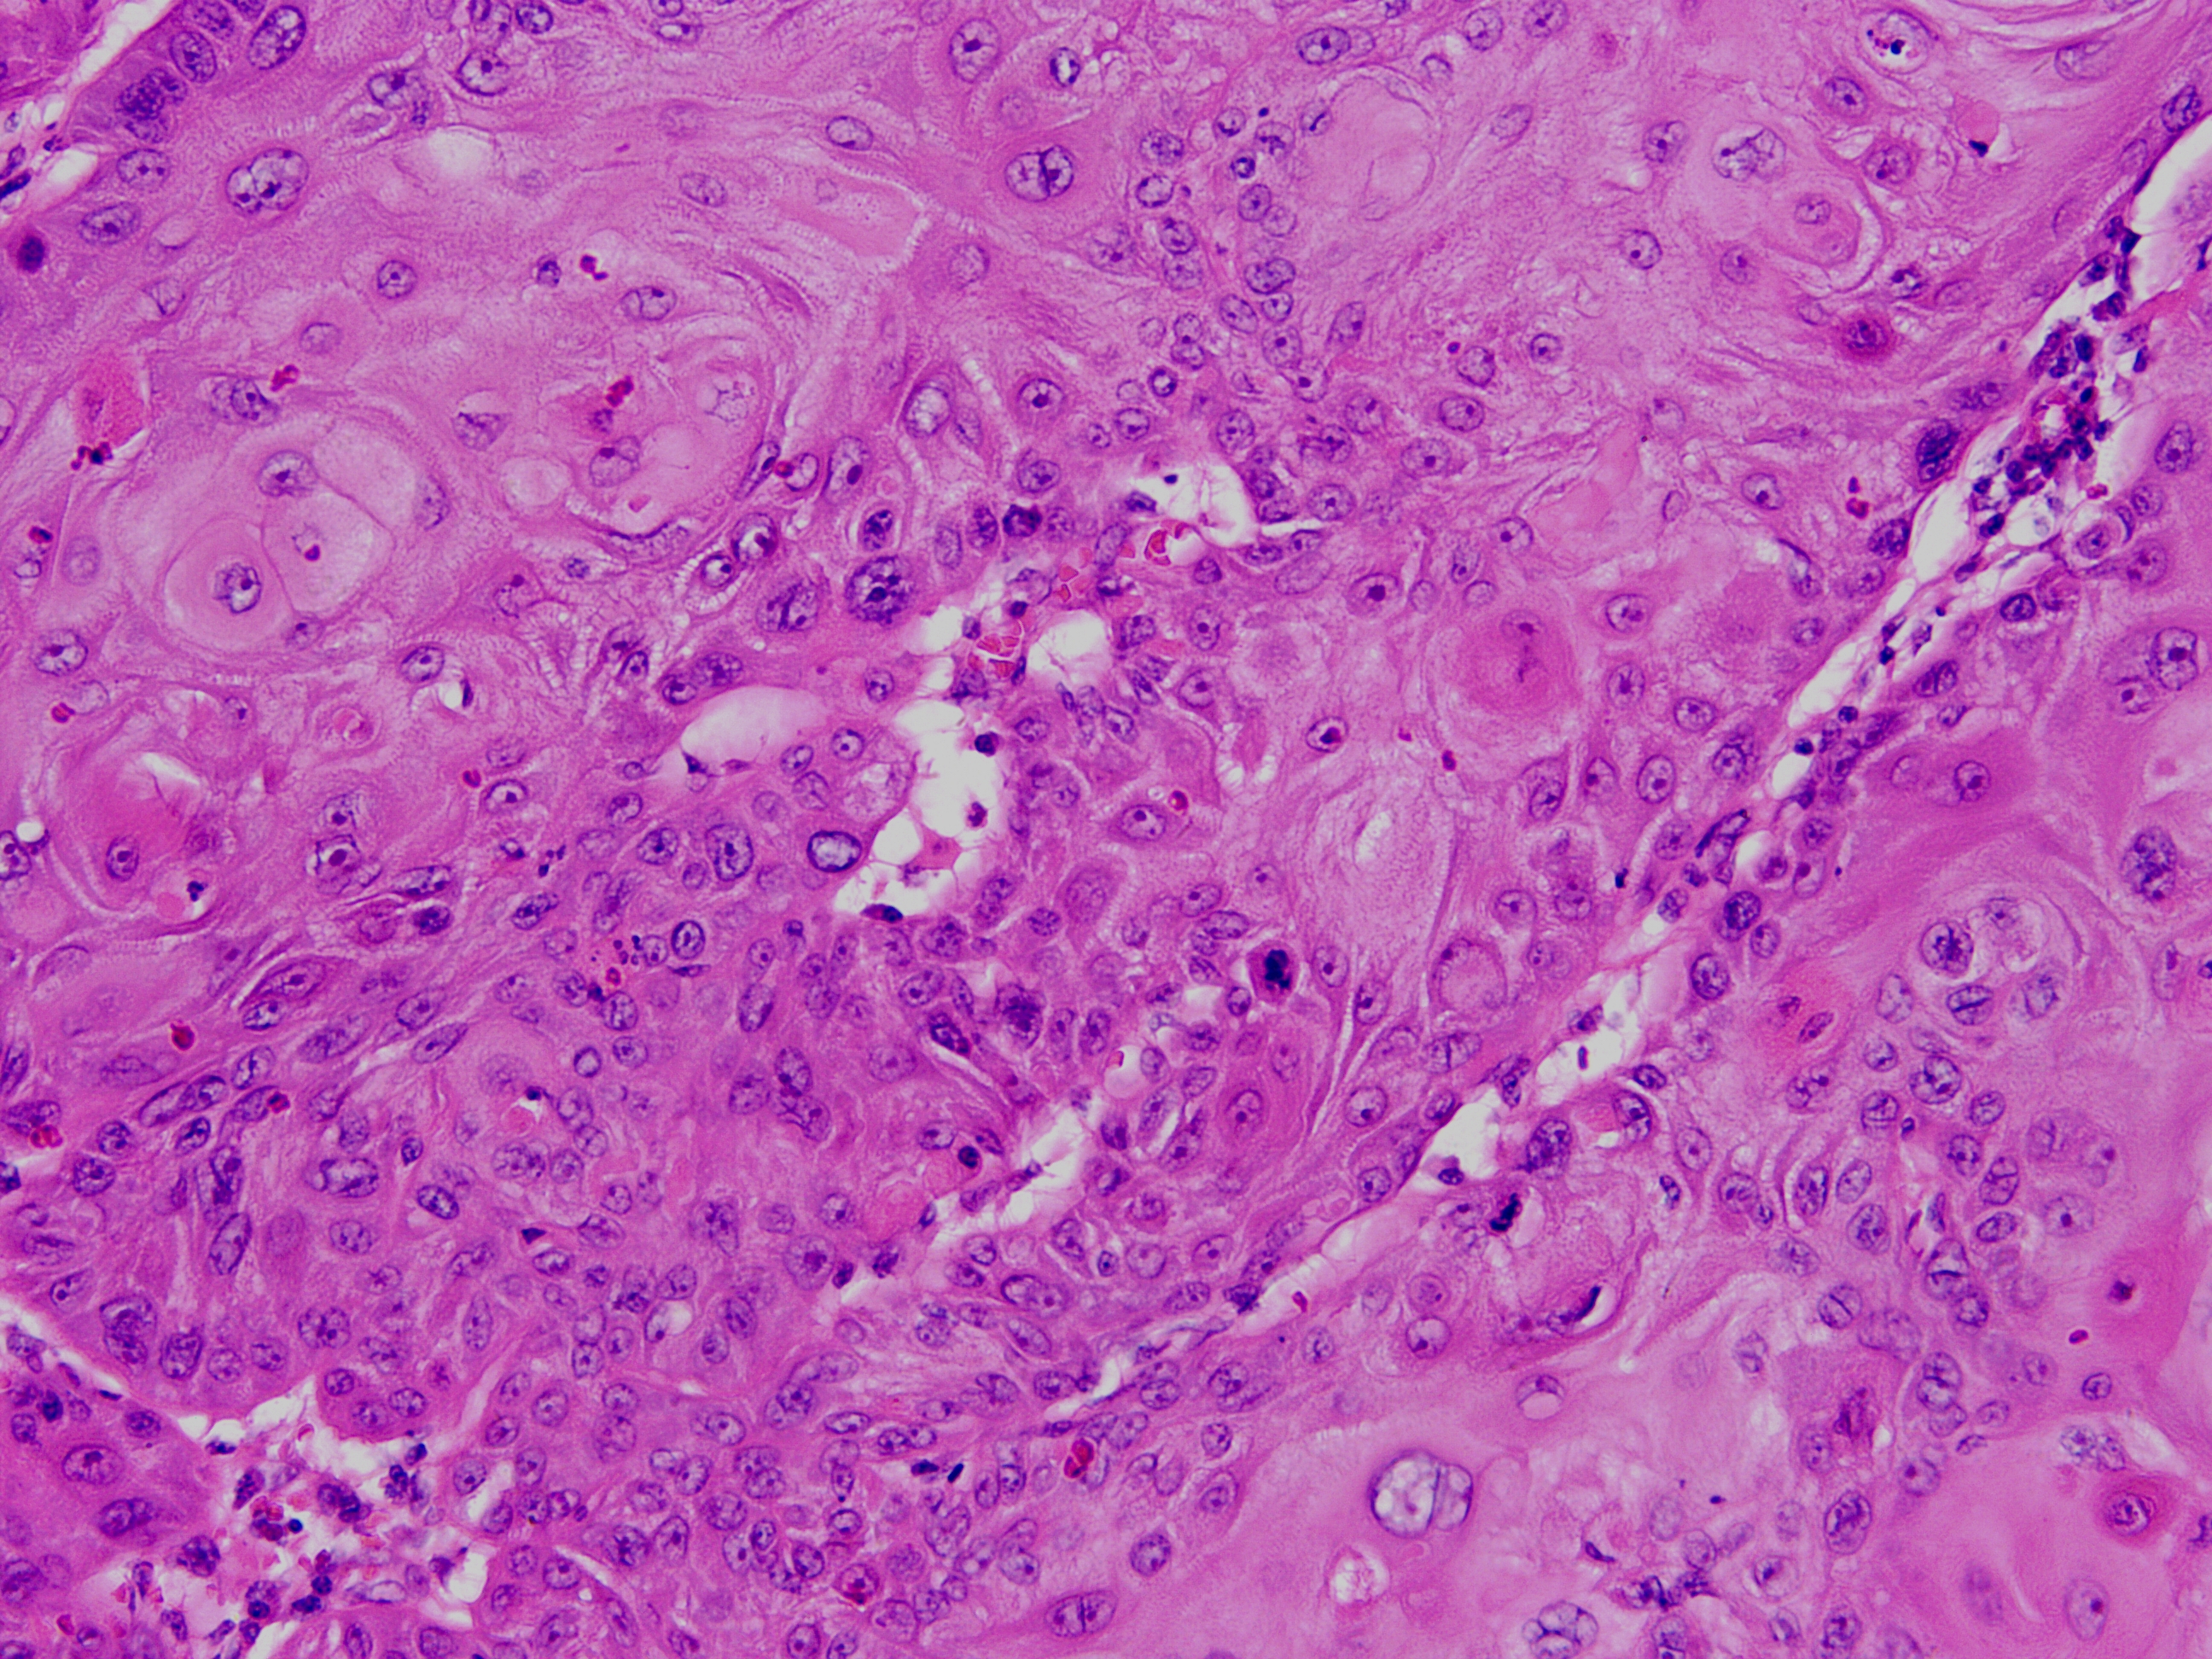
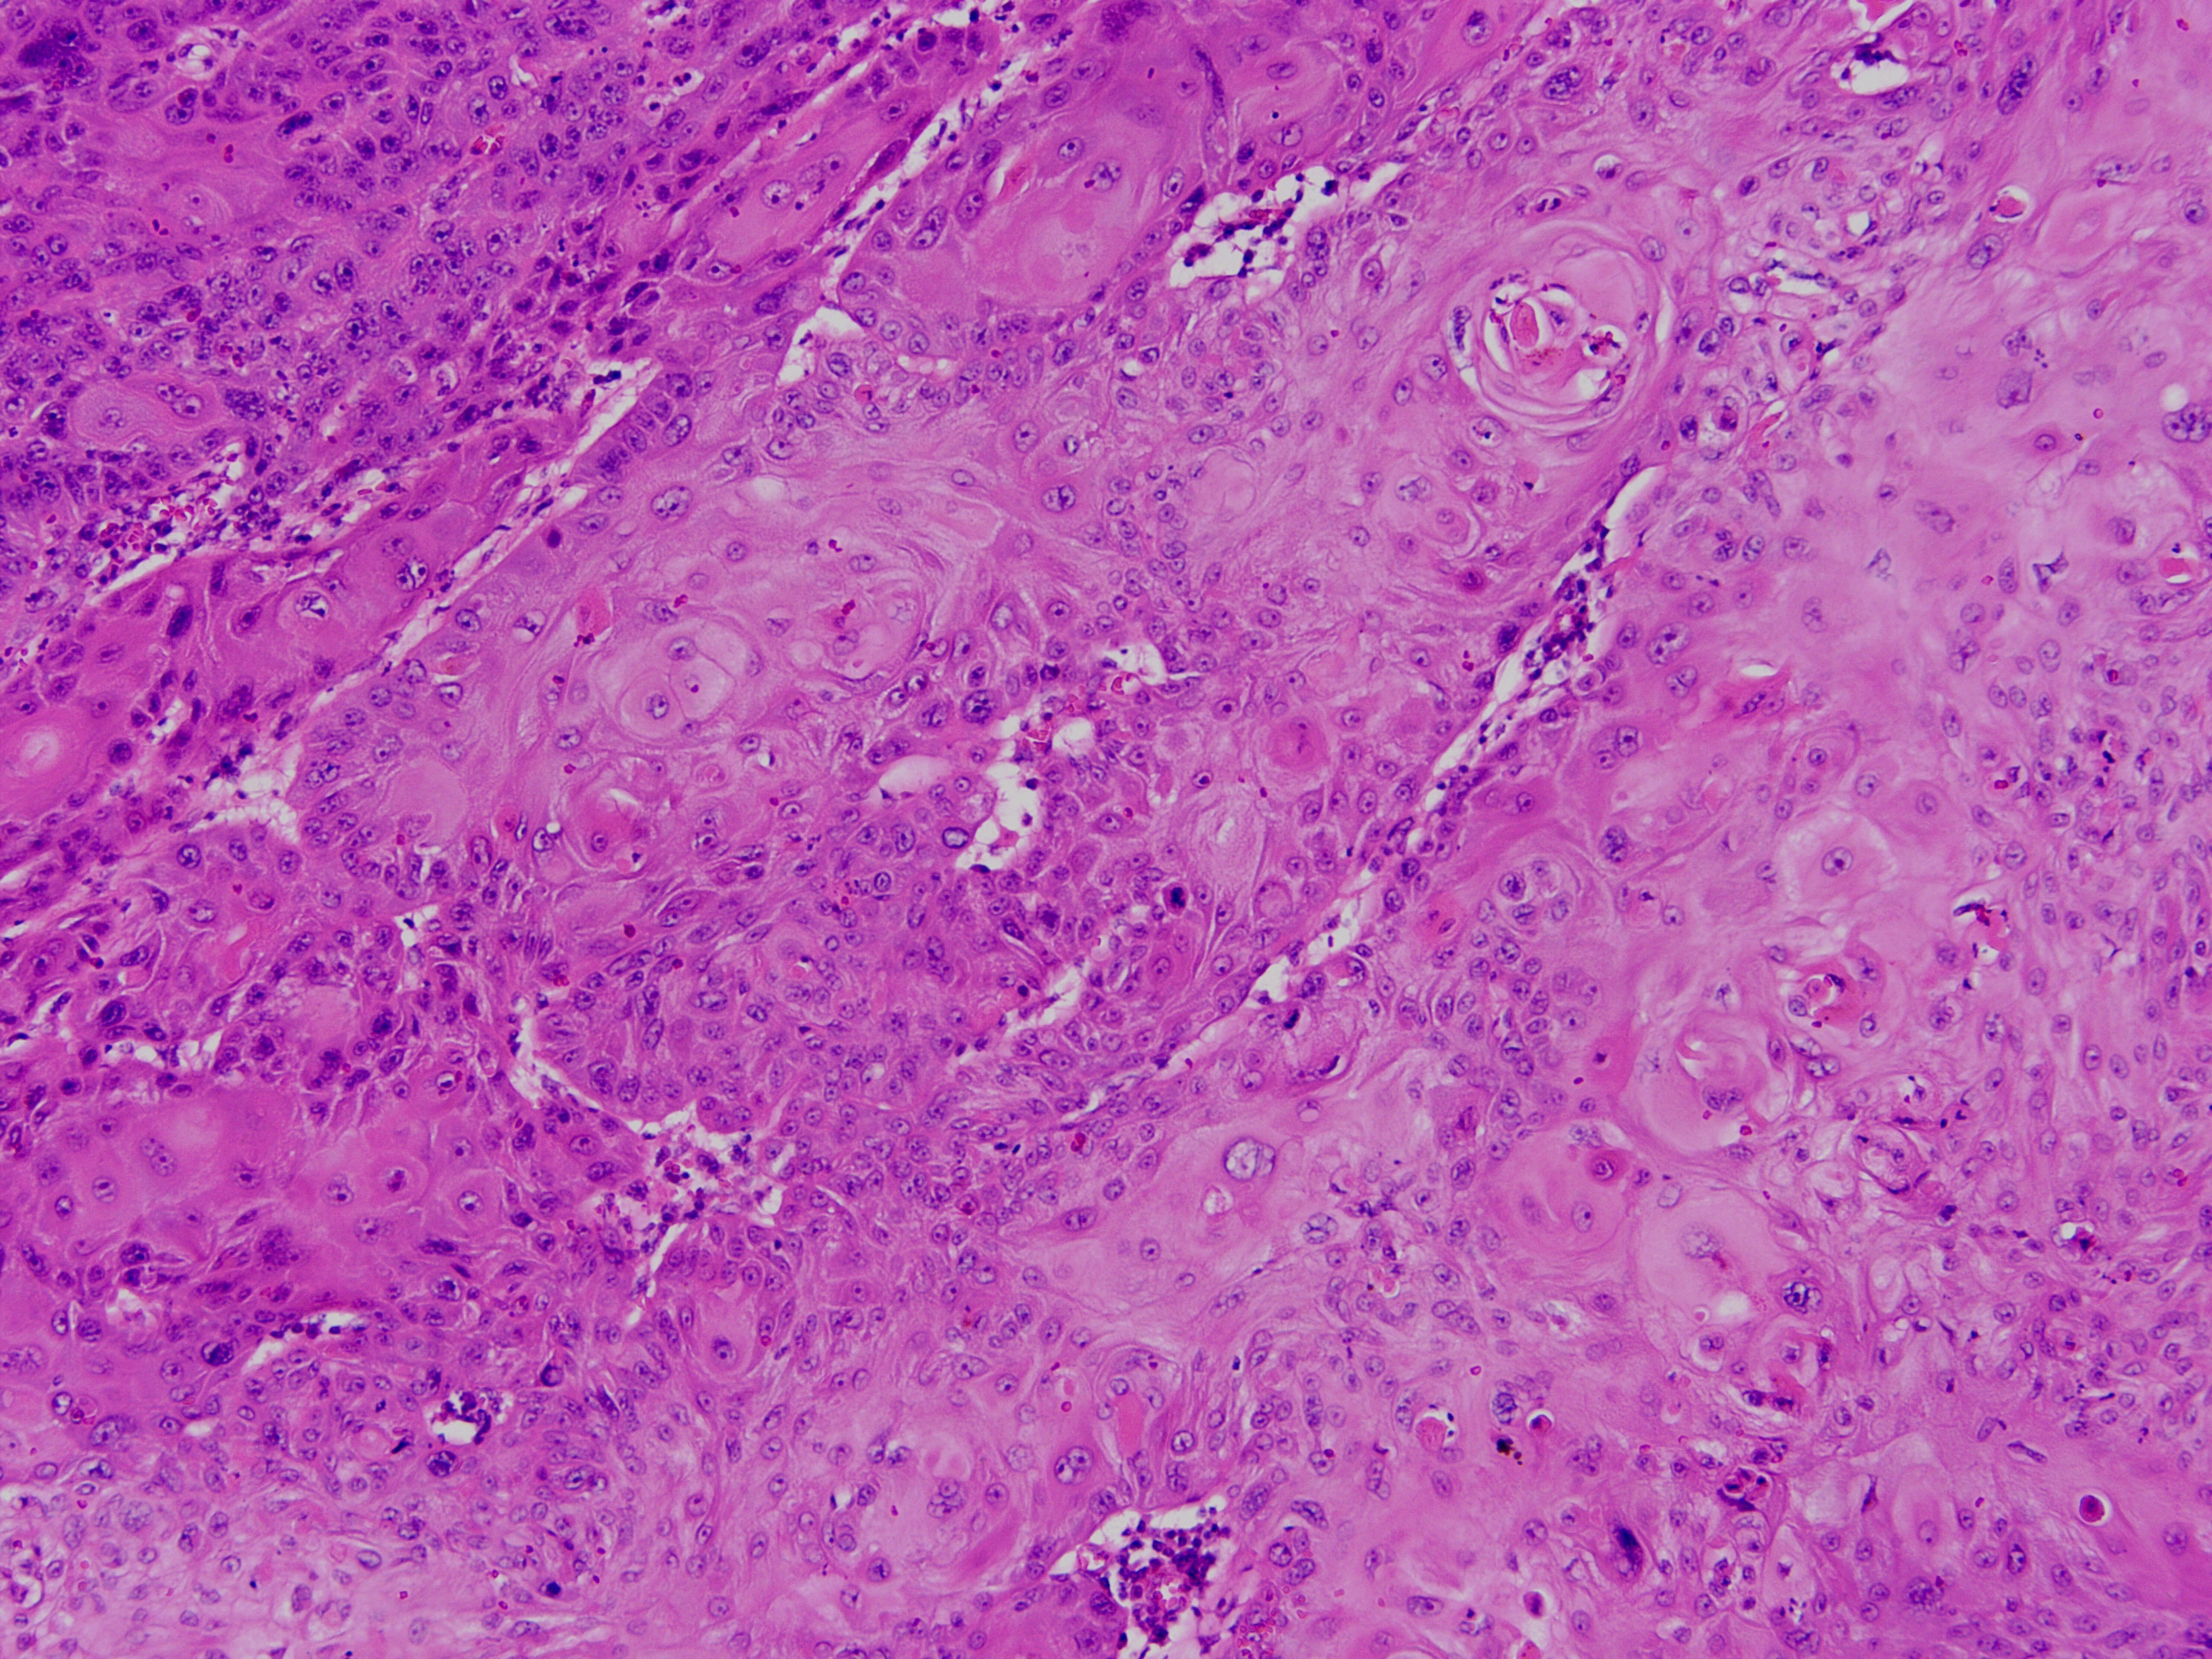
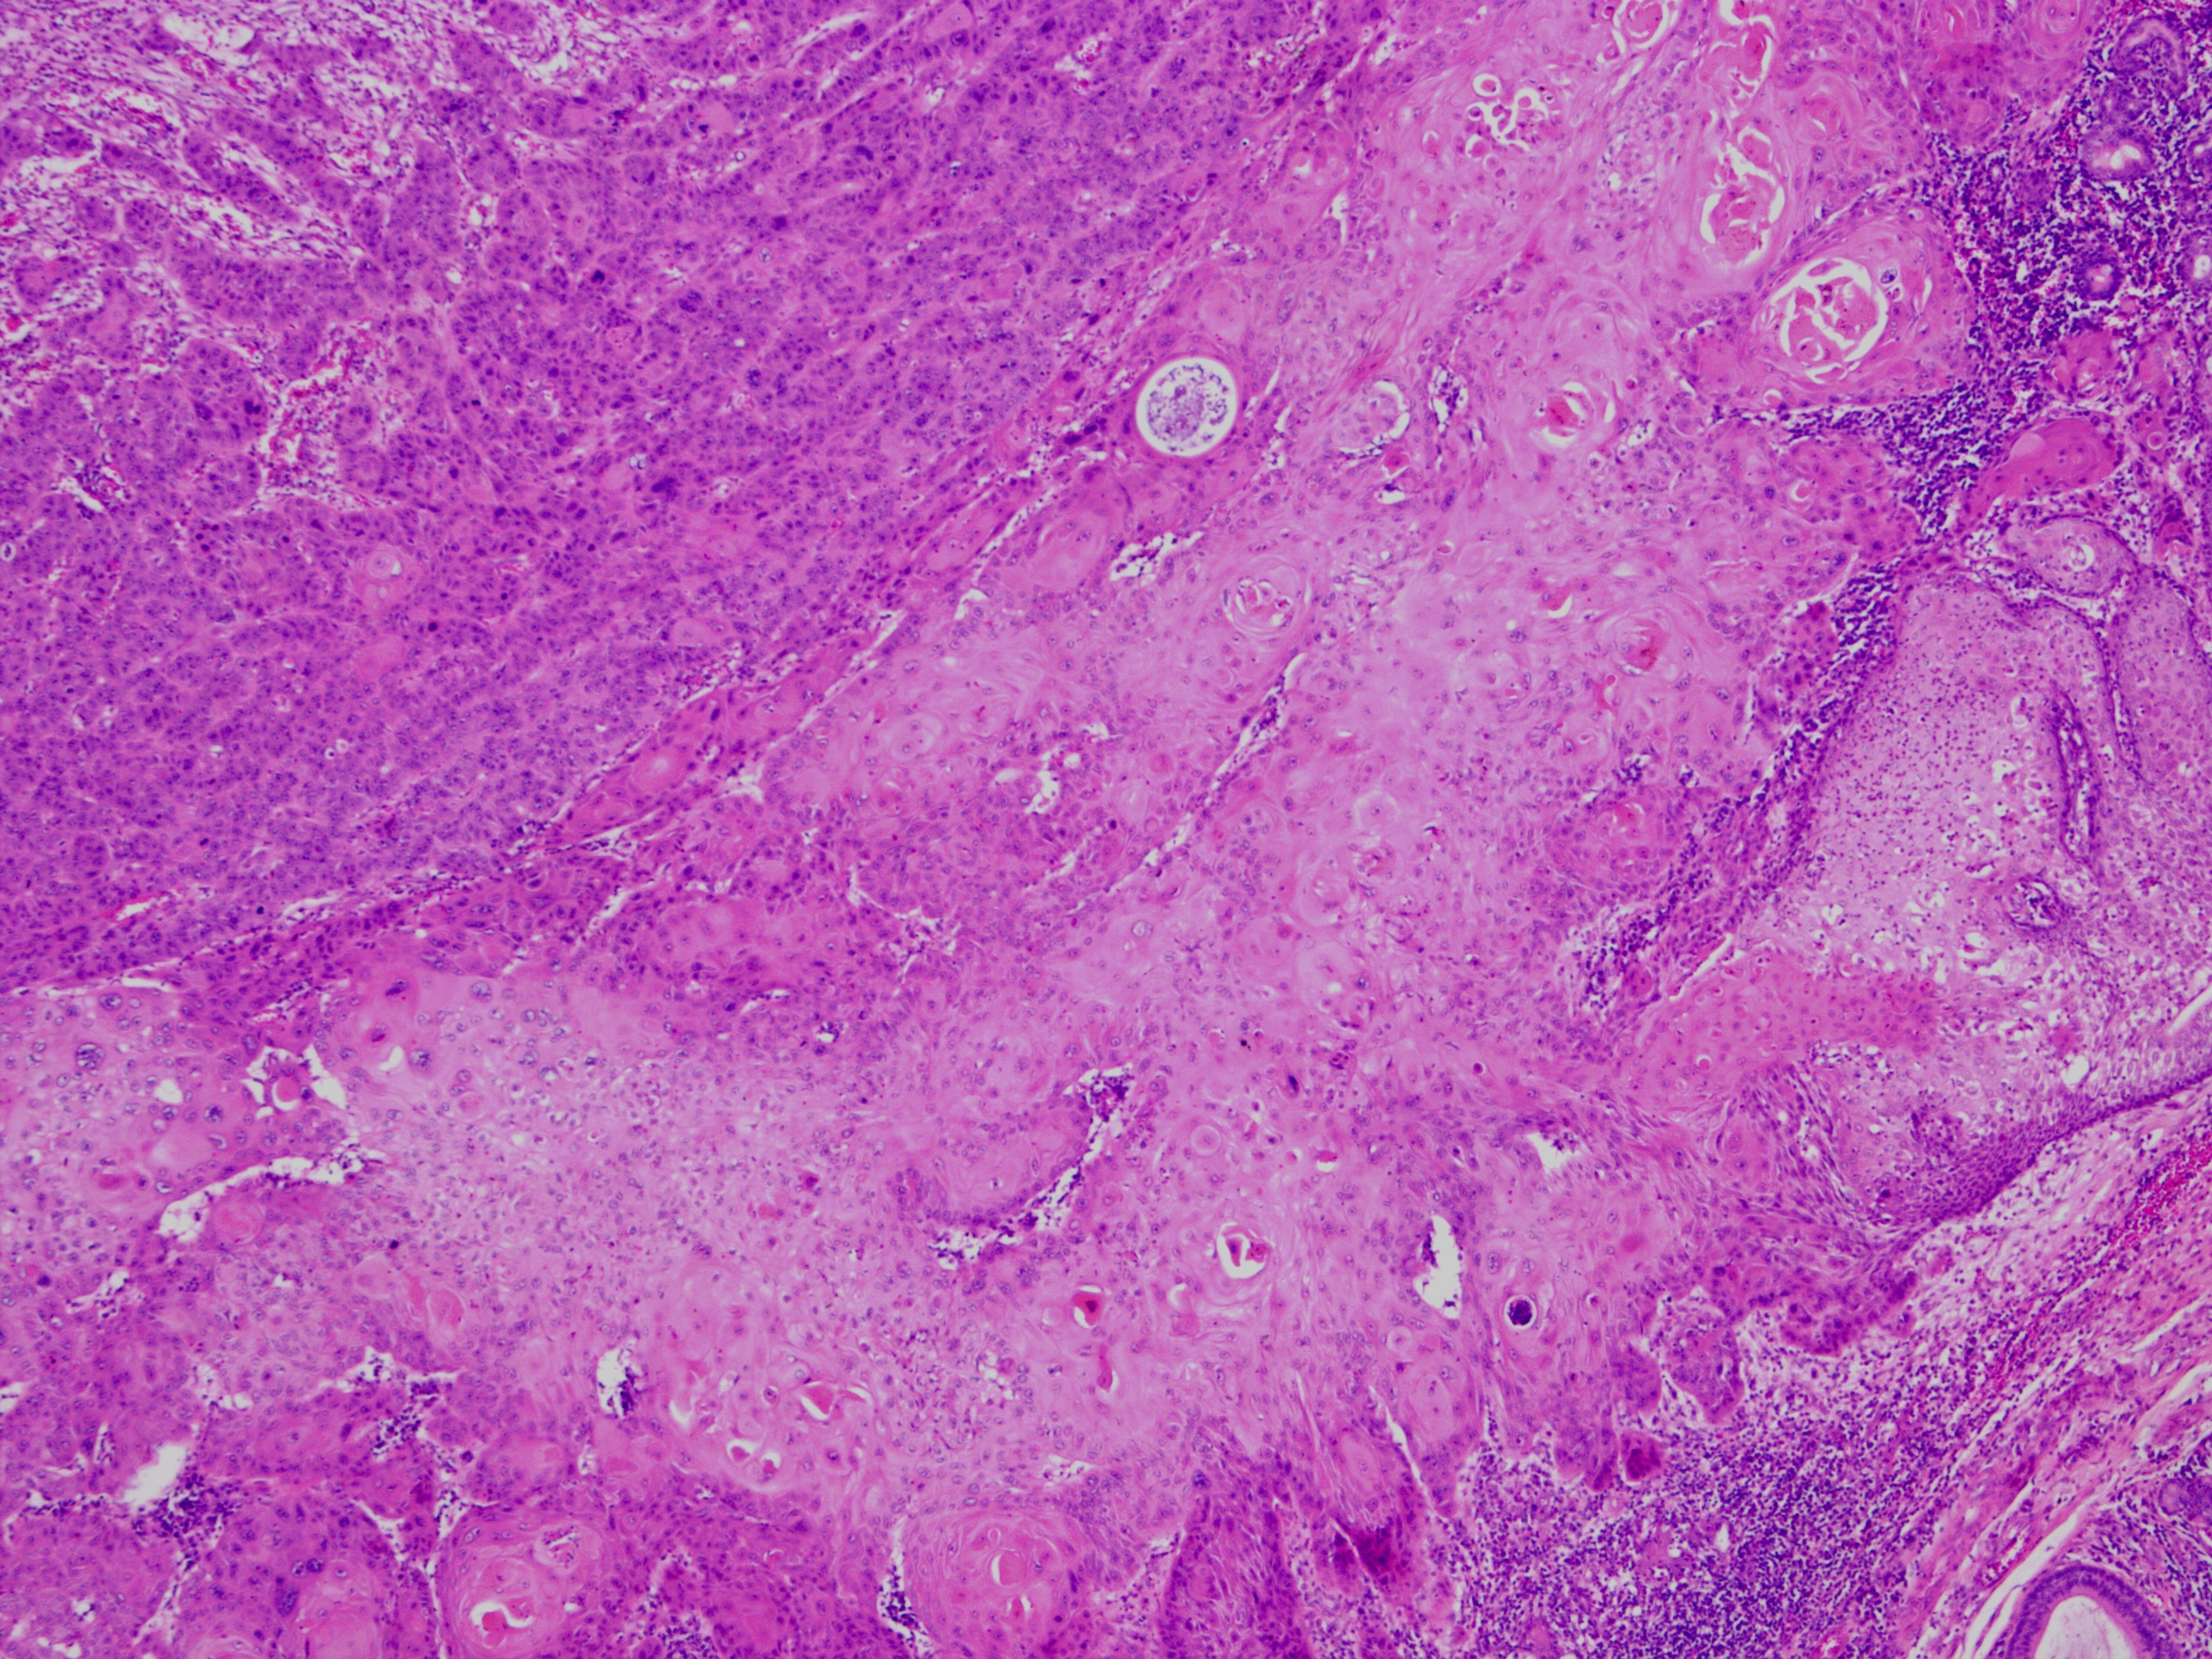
Light microscopy, hematoxylin and eosin stain, tissue from the gingiva or jaw. In view is the center of the lesion at total magnifications of 200×, 100× and 40×, in that order.
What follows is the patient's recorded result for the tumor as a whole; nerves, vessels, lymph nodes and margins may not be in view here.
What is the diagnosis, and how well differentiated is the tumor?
Moderately differentiated squamous cell carcinoma (G2).
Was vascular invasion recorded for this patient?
No.
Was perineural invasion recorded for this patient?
No.
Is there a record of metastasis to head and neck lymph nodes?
No.
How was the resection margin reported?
Clear of tumor.